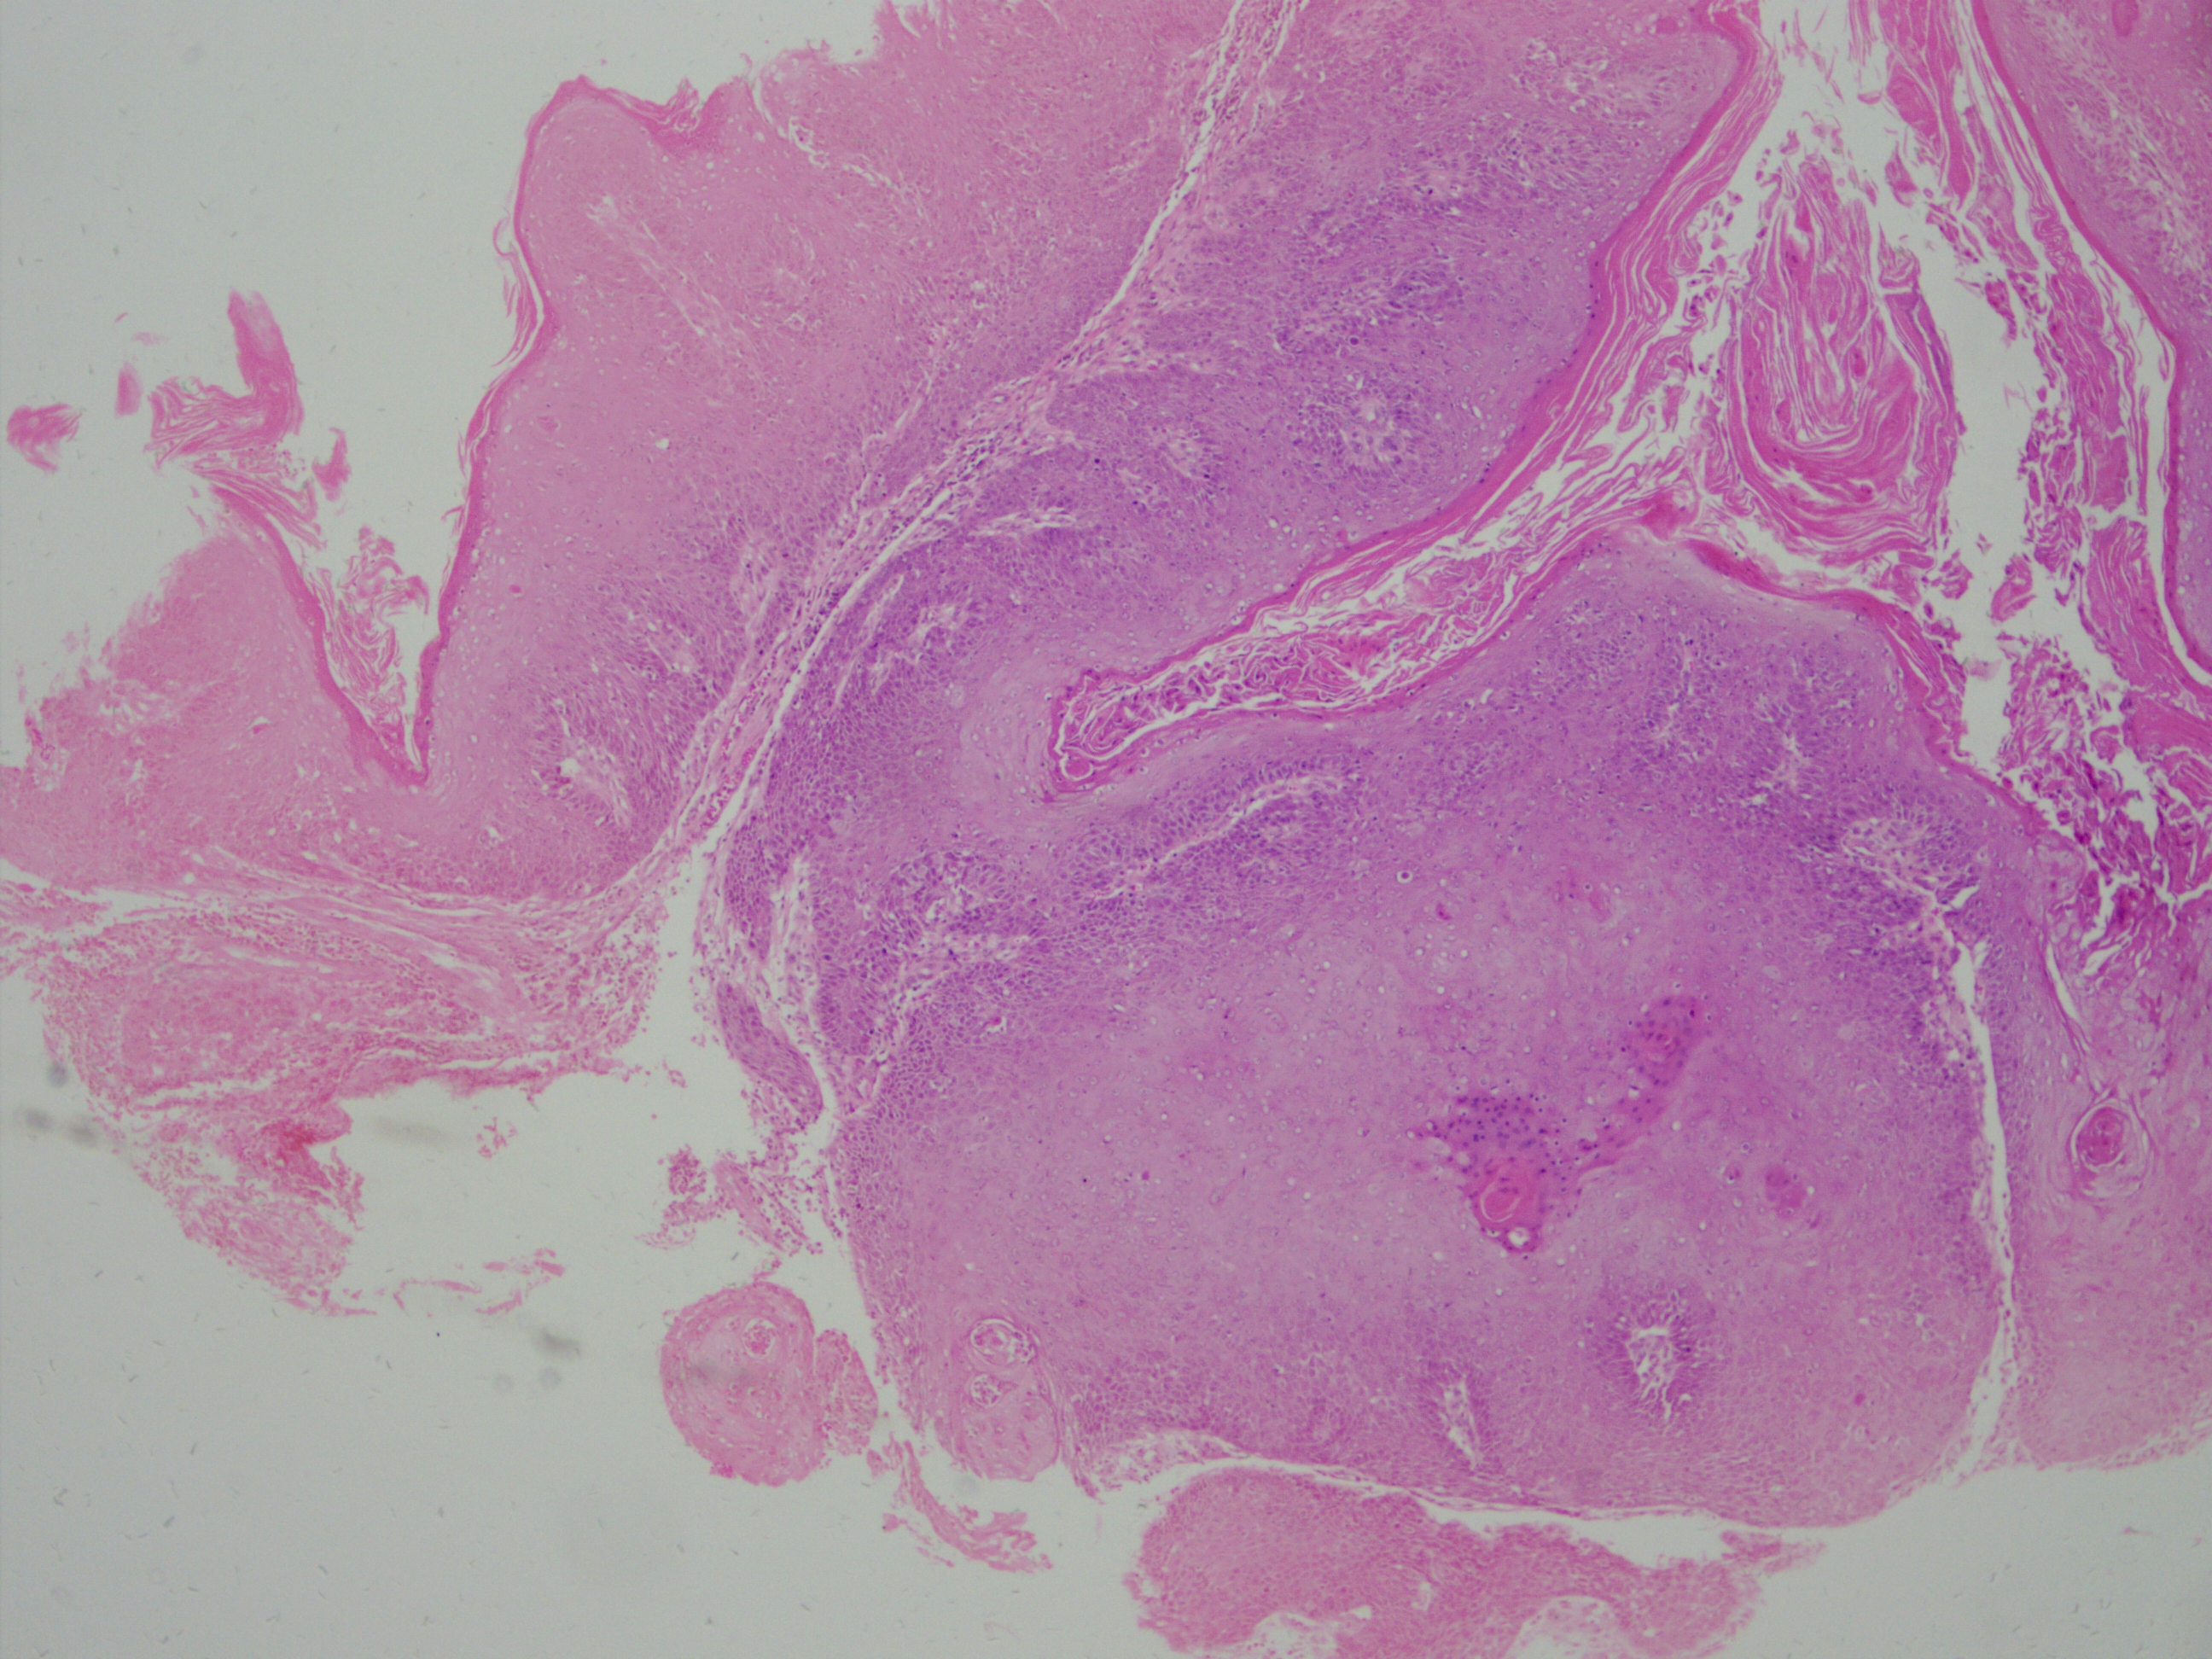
Above: 4x objective.
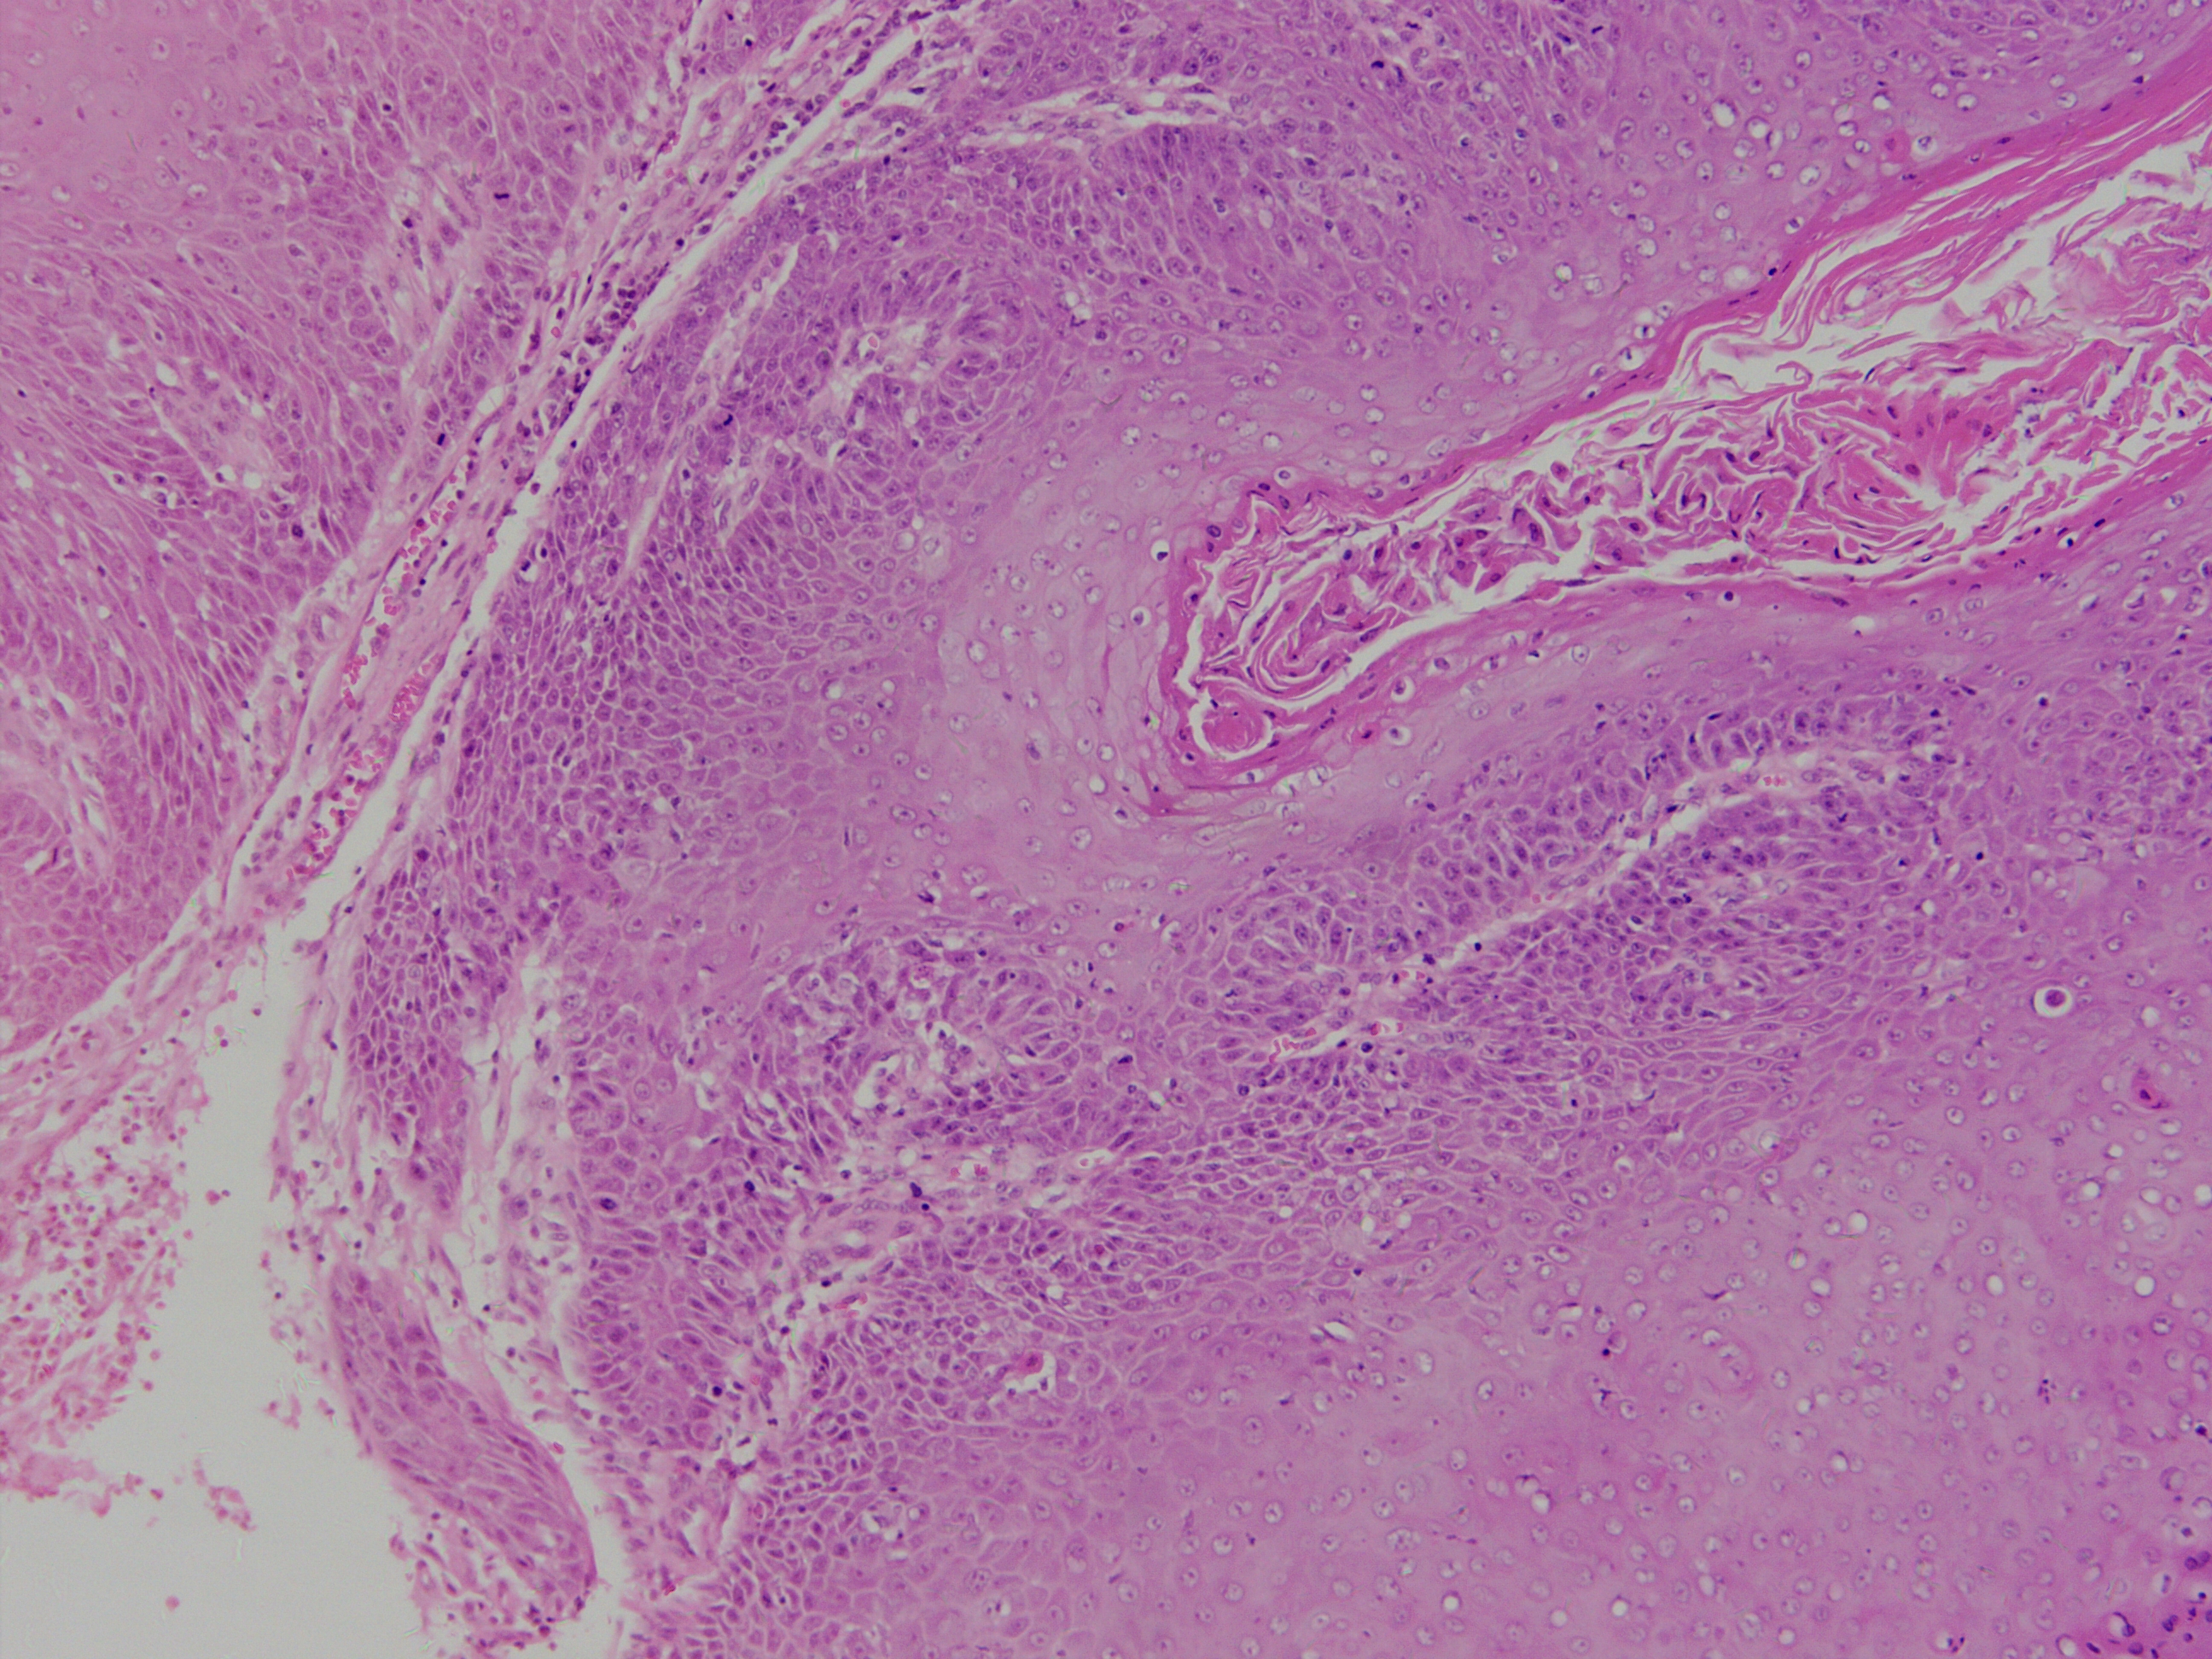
Above: 10x objective.
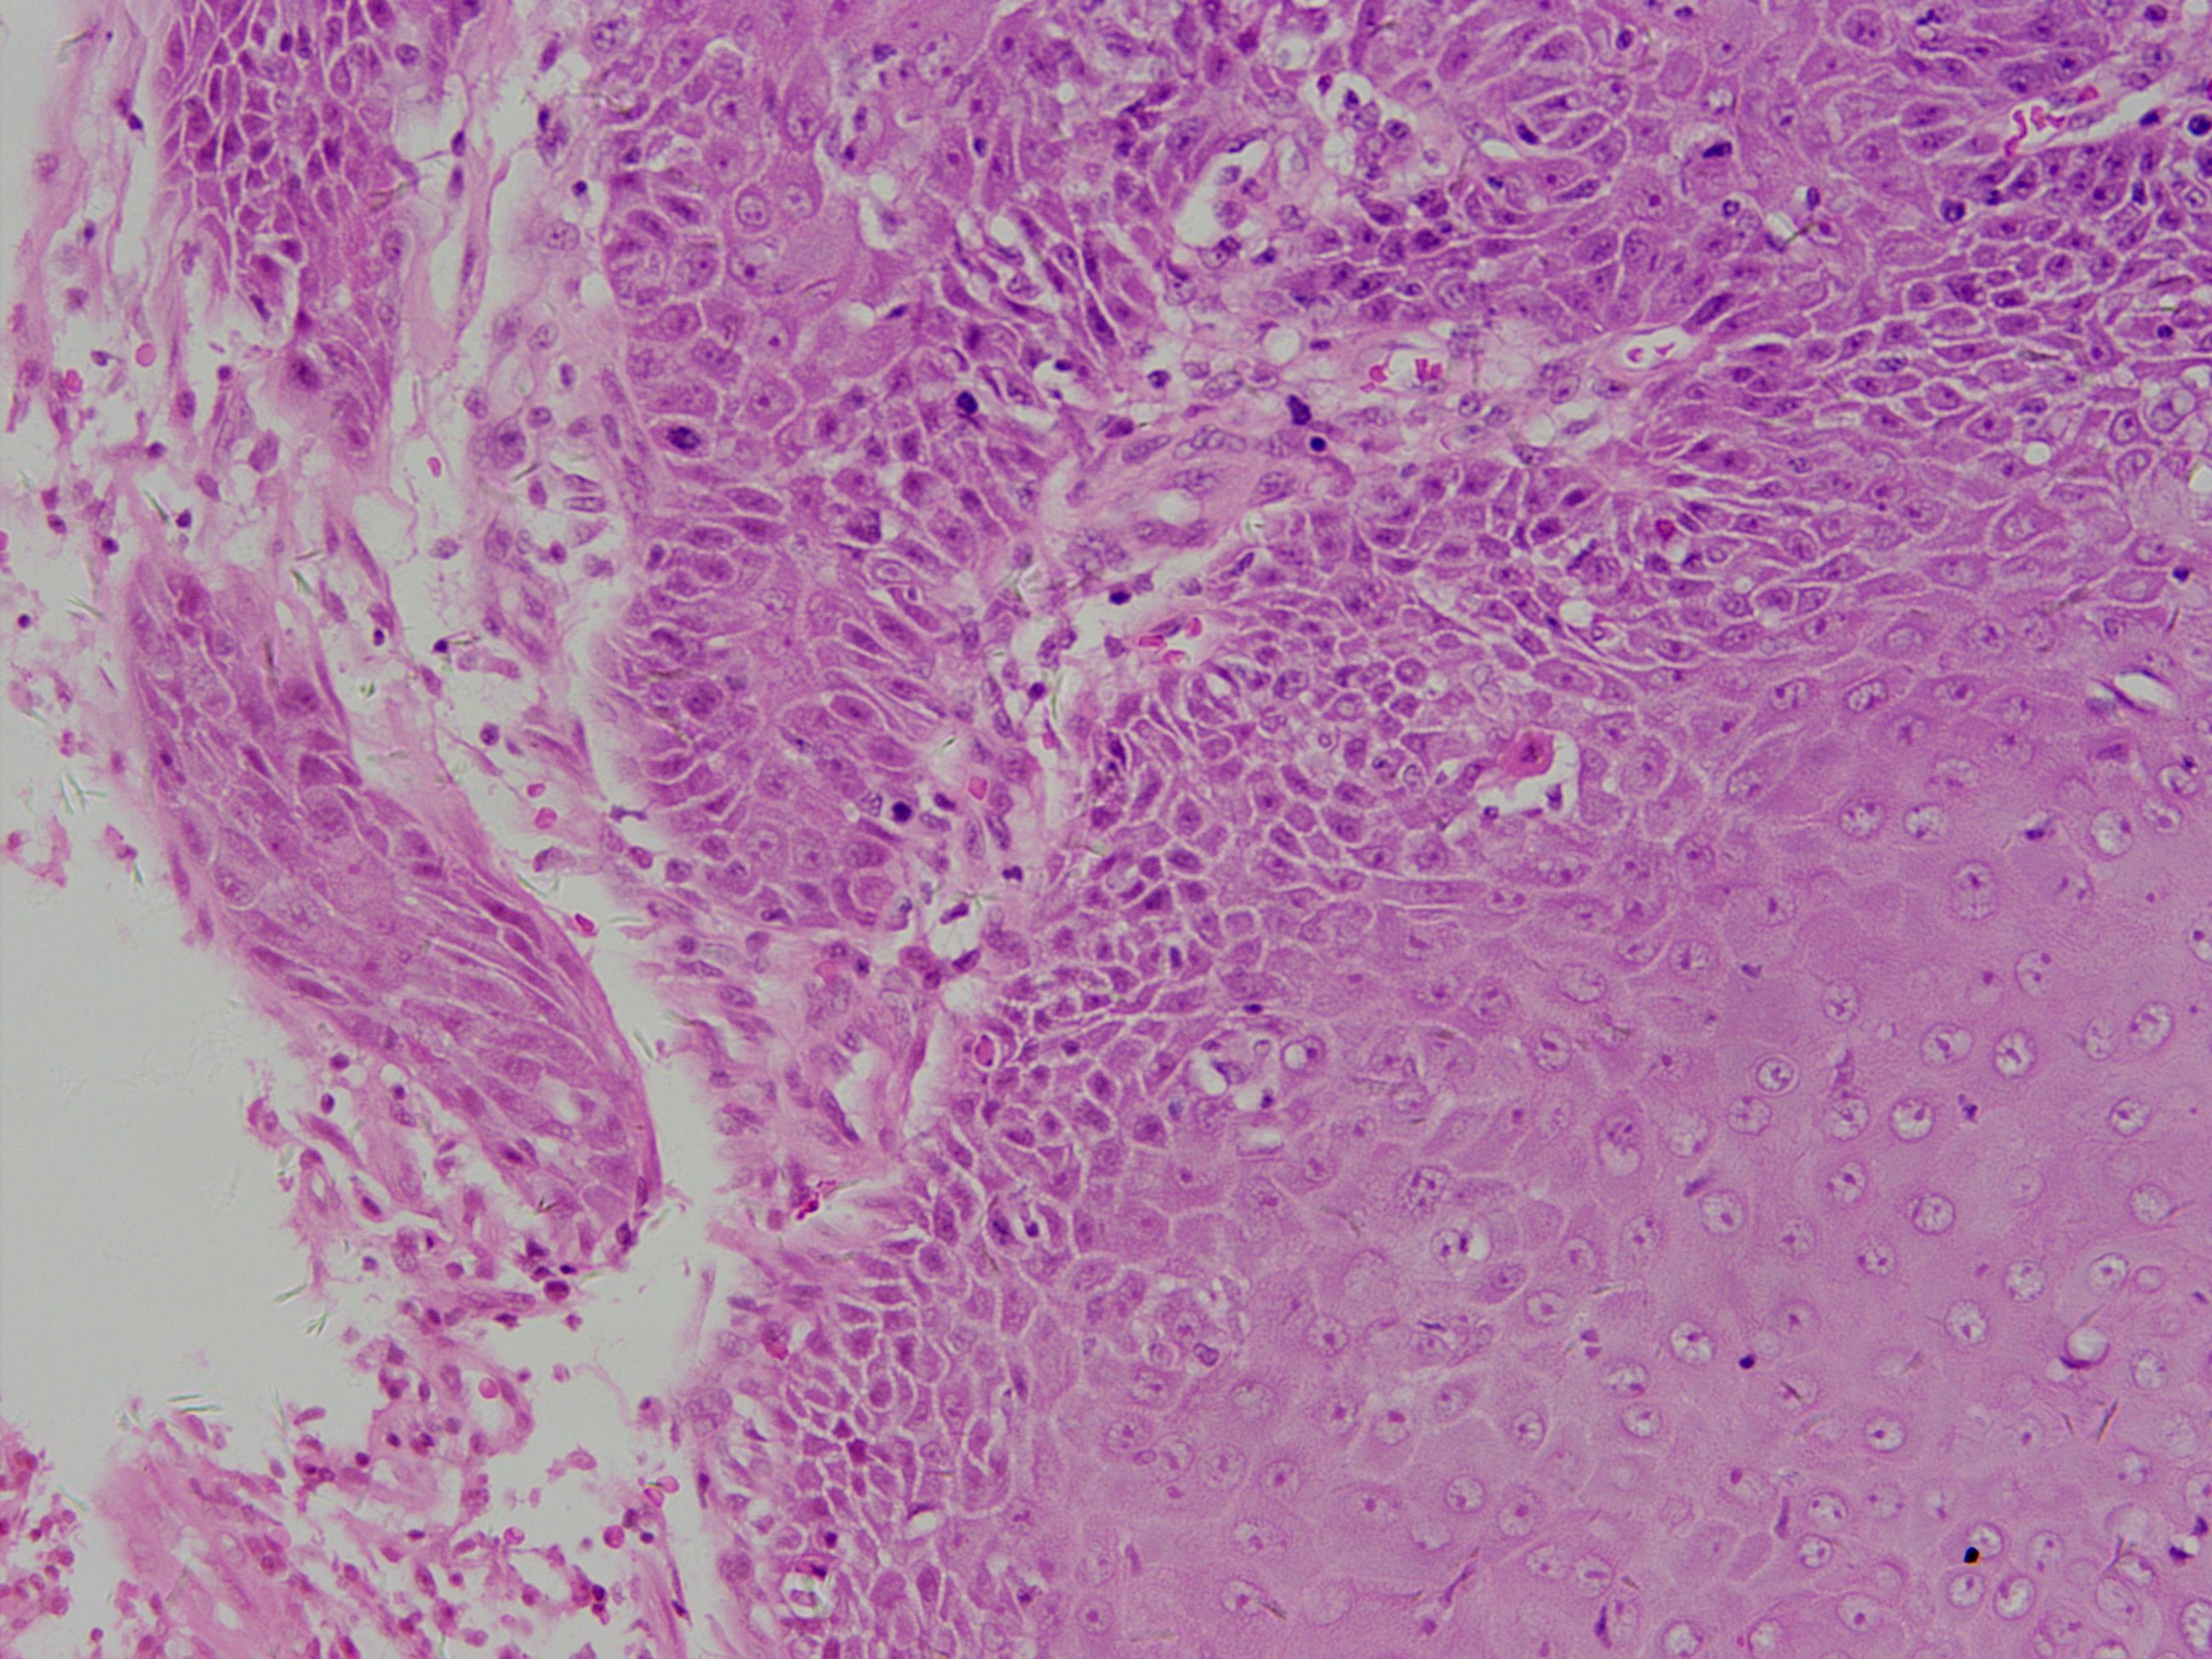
Above: 20x objective.
Light microscopy, hematoxylin and eosin stain, tissue from the gingiva or jaw. In view is the core of the tumor.
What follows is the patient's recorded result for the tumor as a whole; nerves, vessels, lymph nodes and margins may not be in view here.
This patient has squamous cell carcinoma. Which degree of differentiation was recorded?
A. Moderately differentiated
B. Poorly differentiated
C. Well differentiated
Answer: C. Well differentiated.
The record does not list perineural invasion (PNI), intravascular tumor emboli or lymph node metastasis. The record gives the surgical margin as clear of tumor.